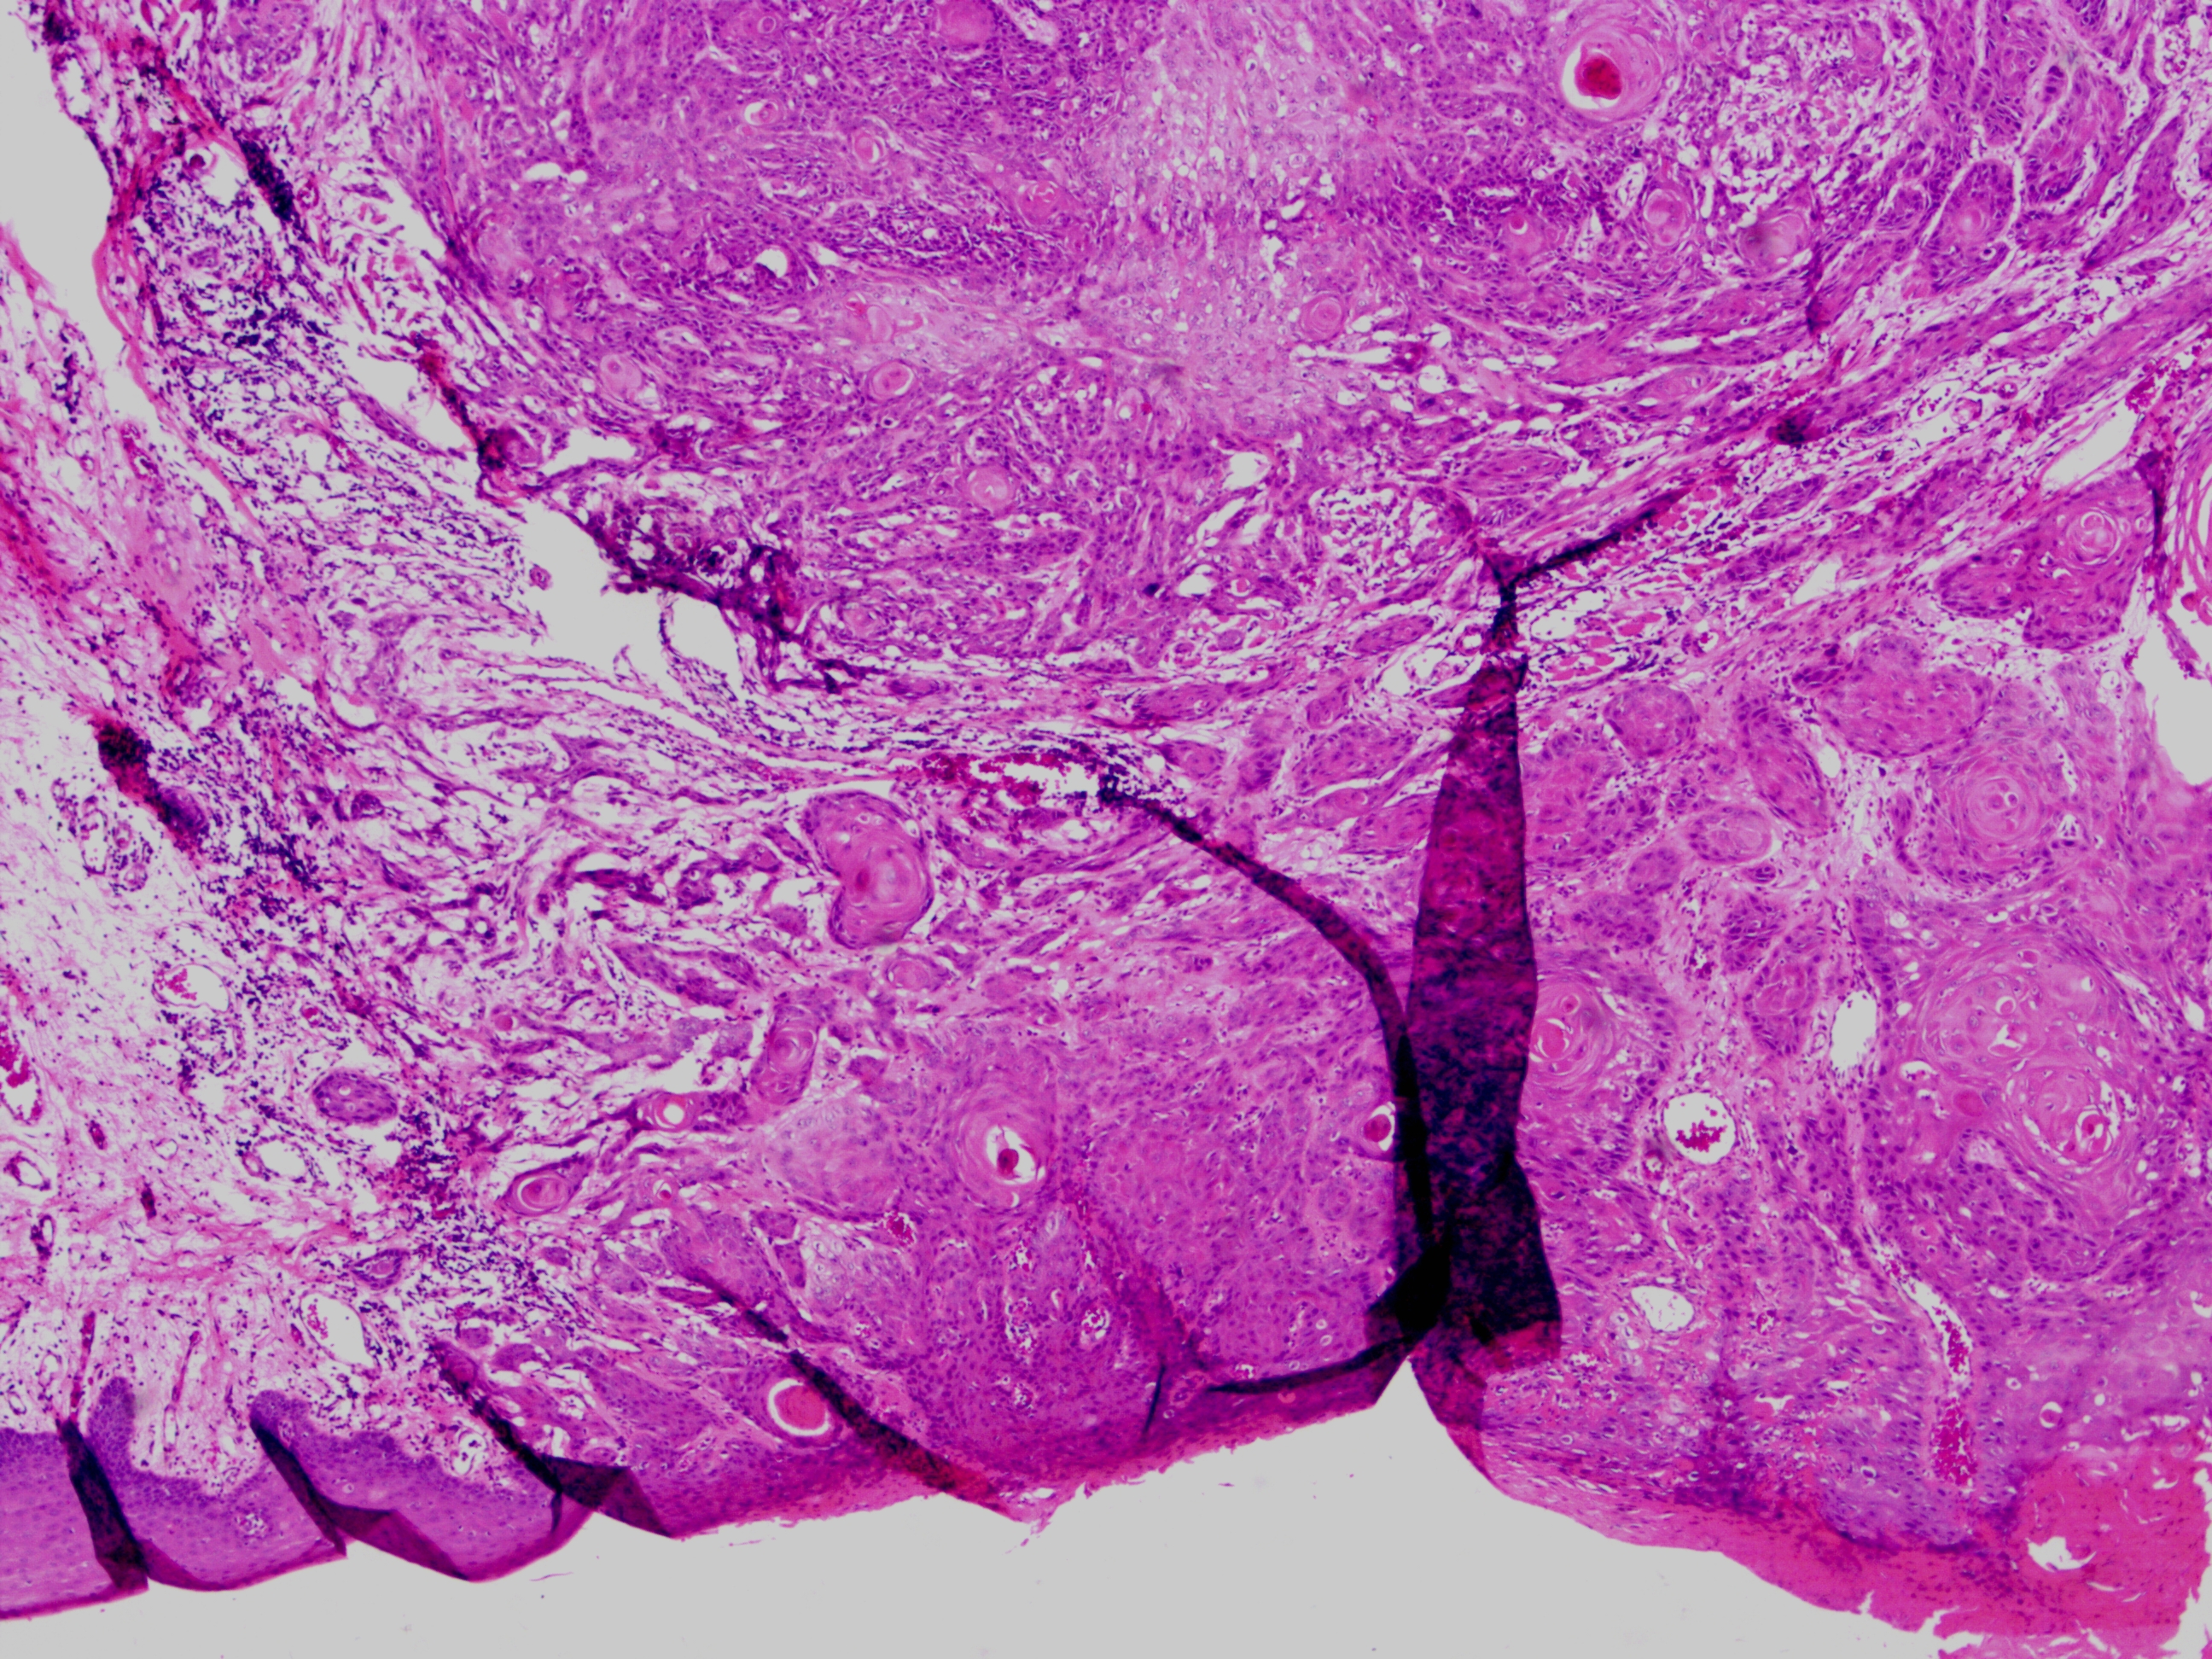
Image 1: H&E stain, ×40.
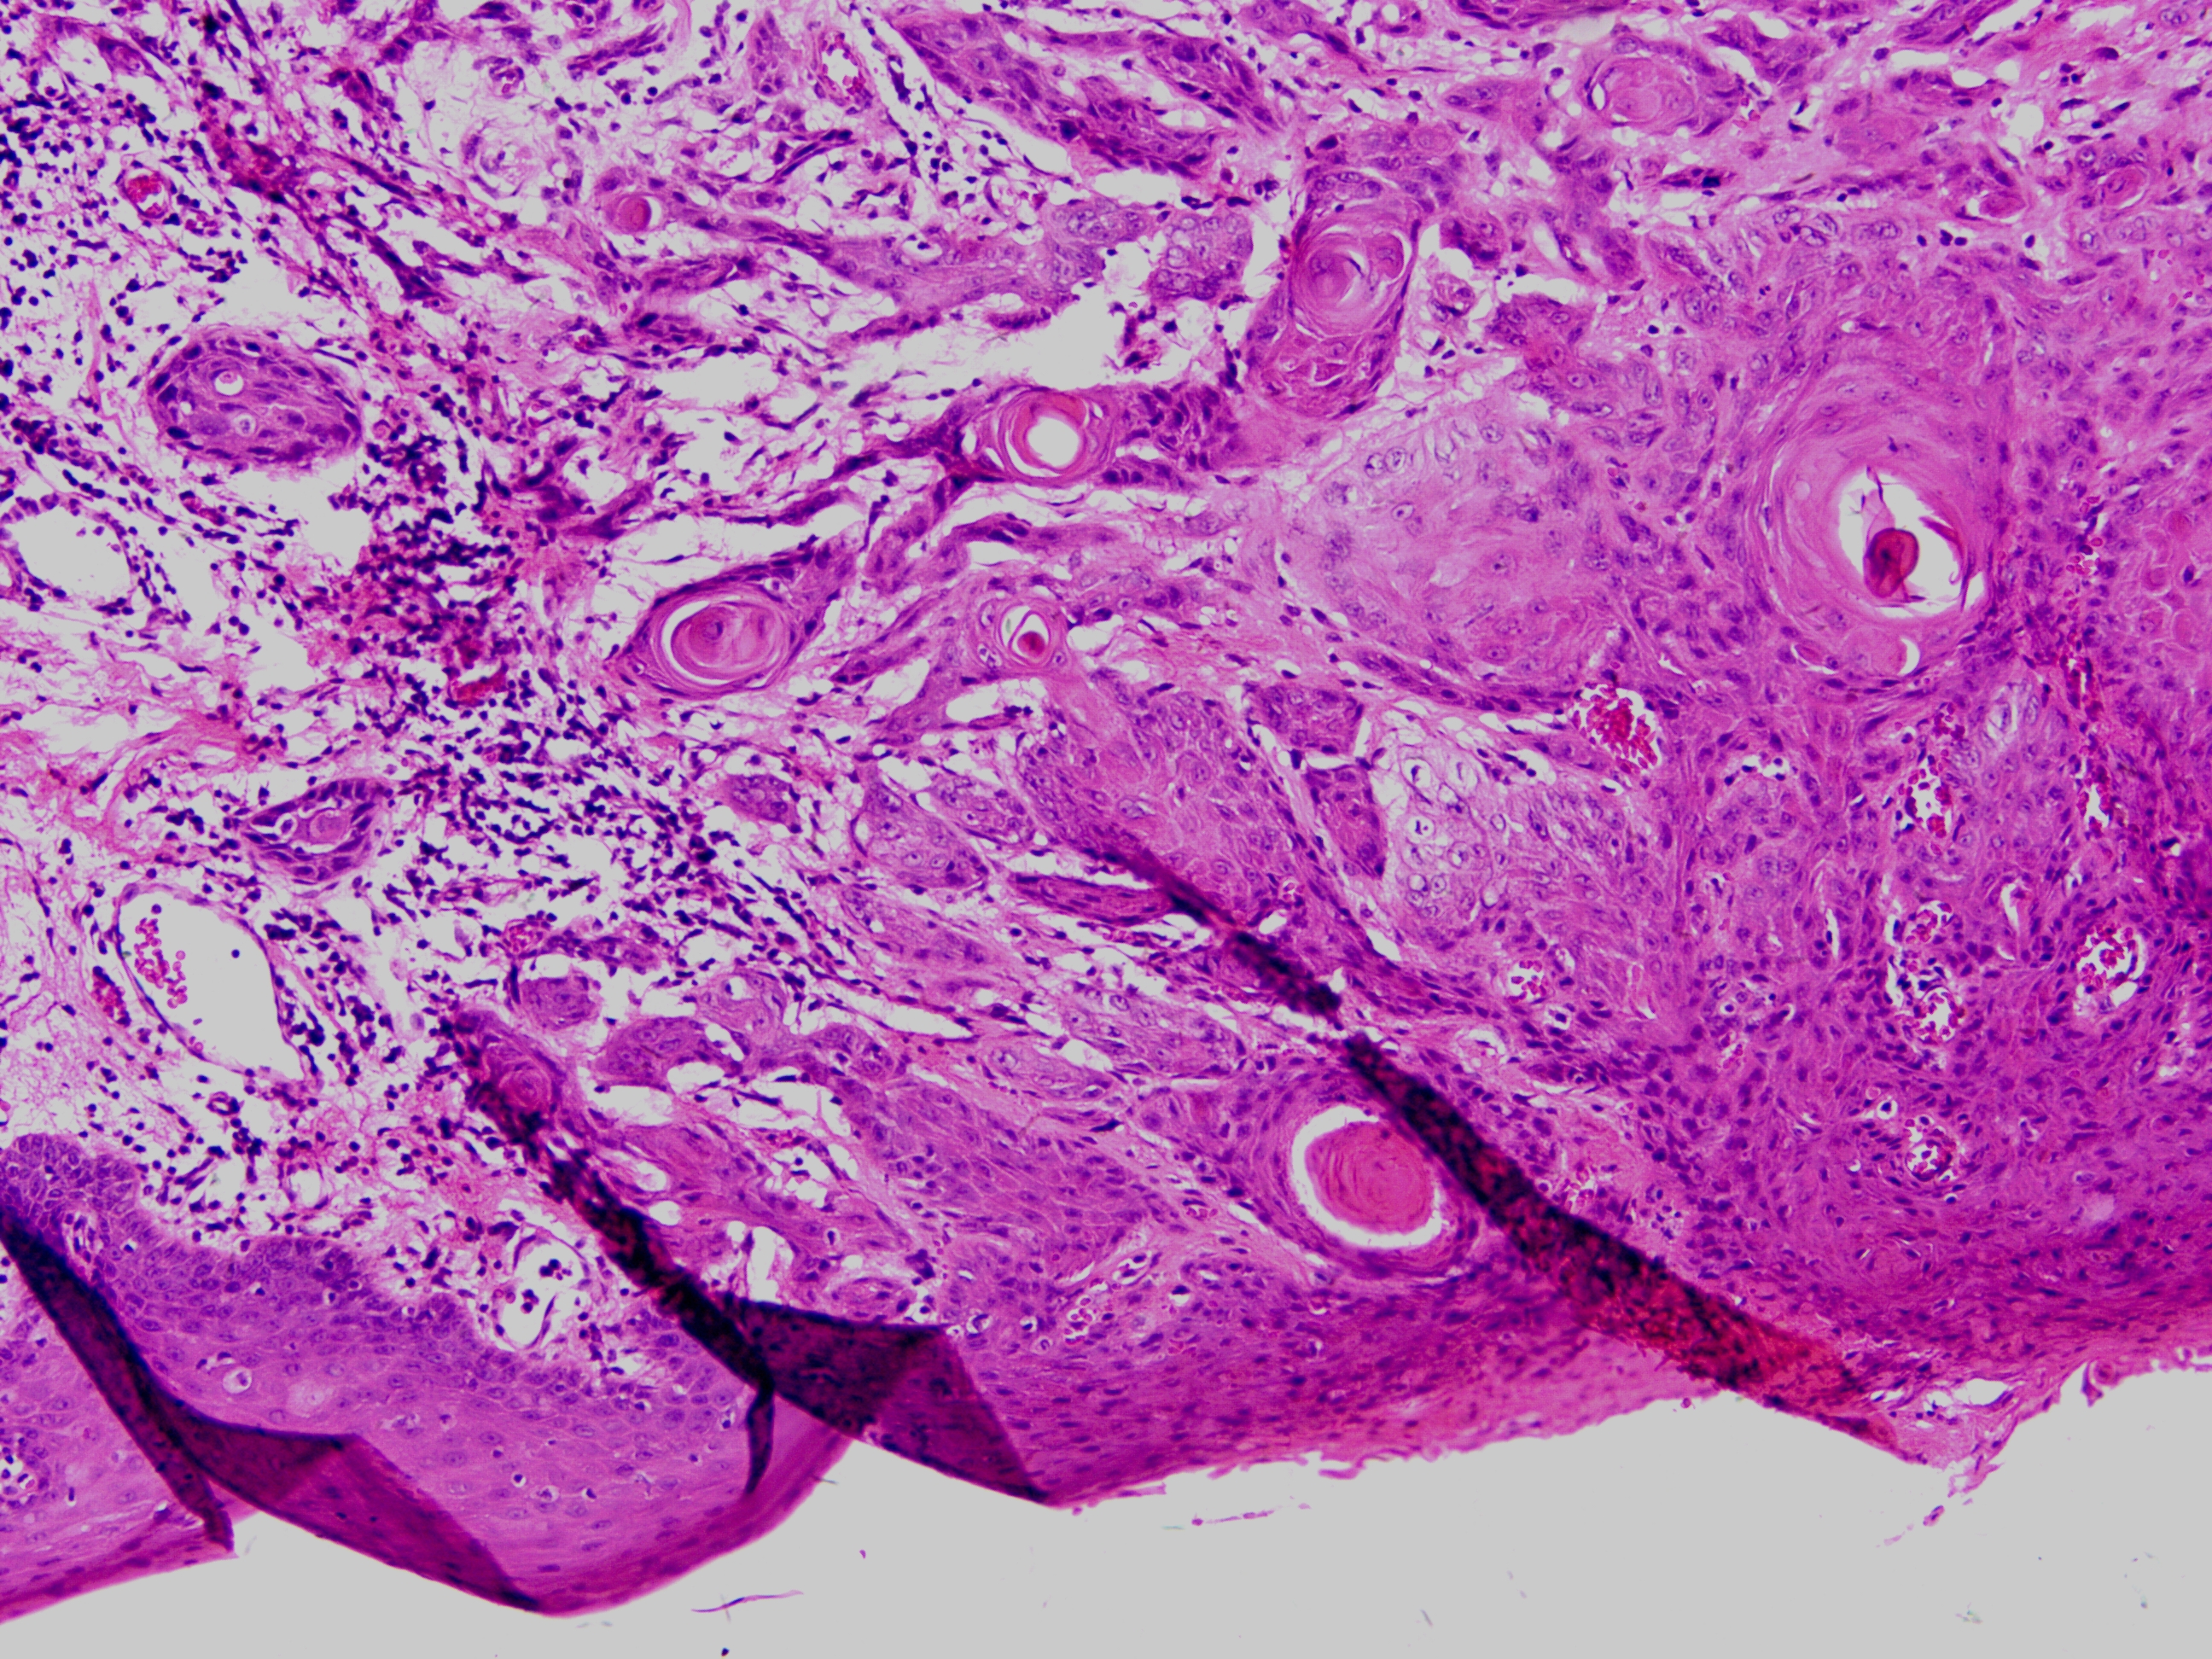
Image 2: H&E stain, ×100.
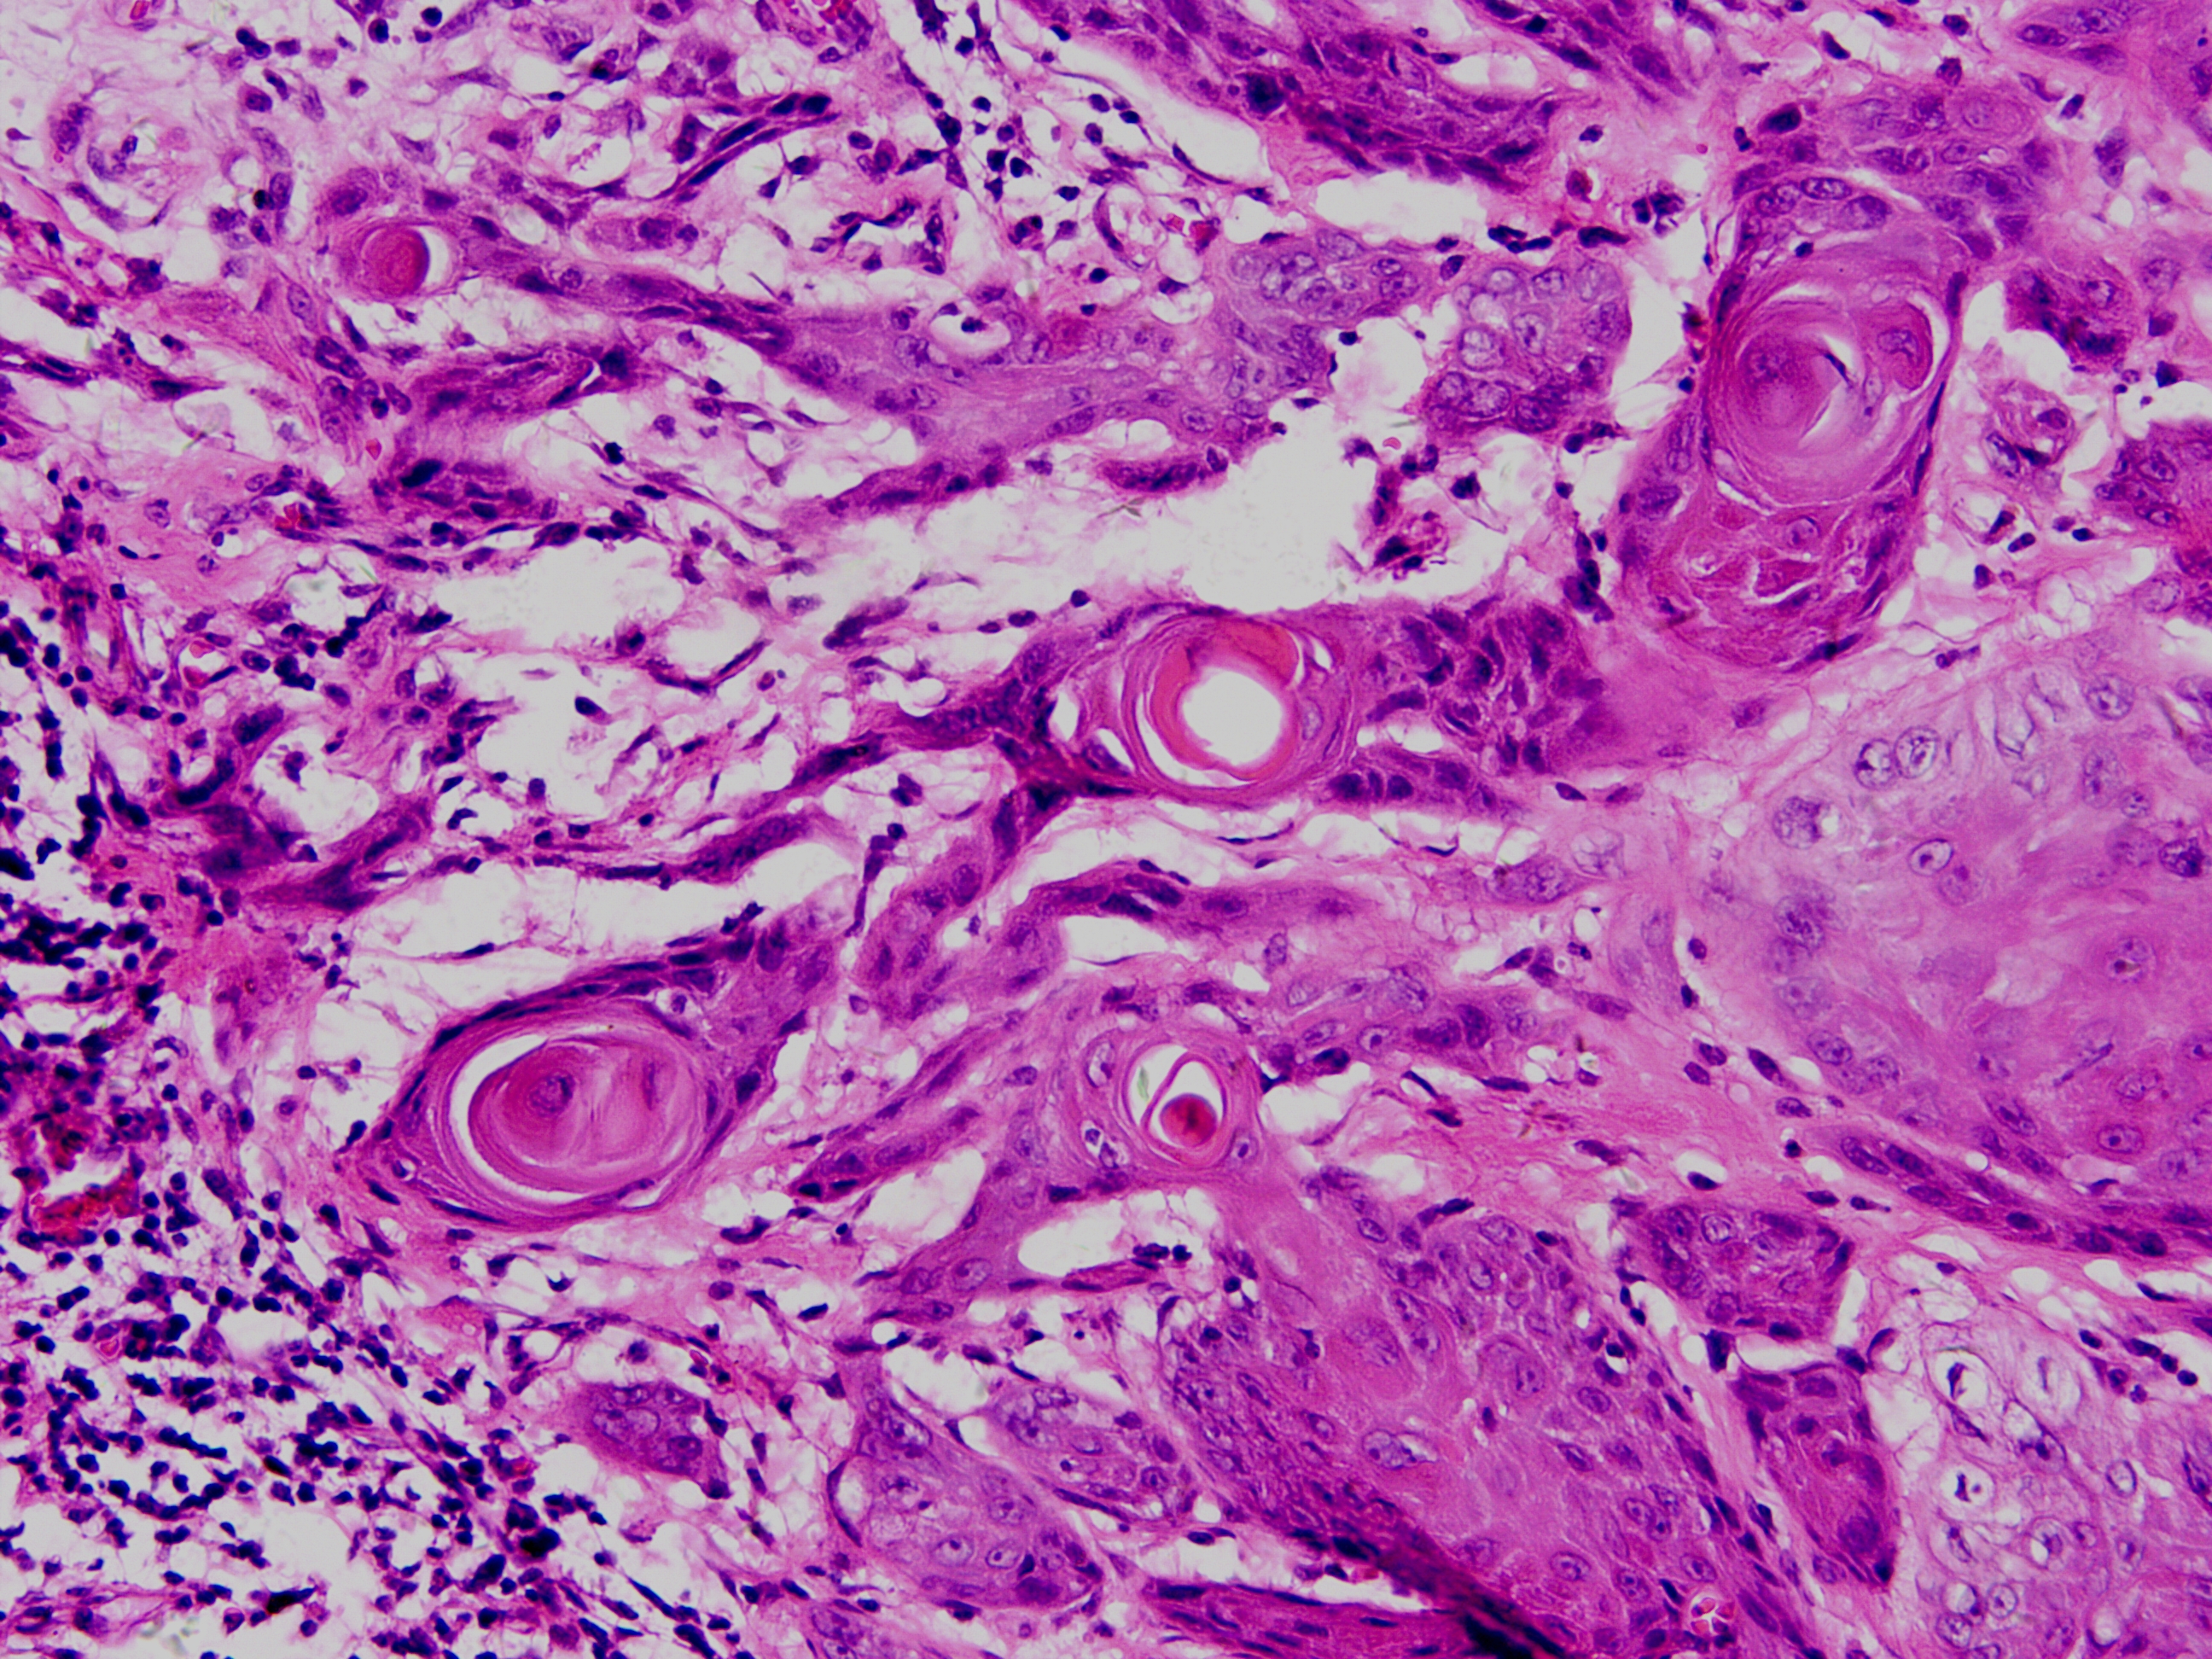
Image 3: H&E stain, ×200.
Formalin-fixed, paraffin-embedded tissue from the tongue, stained with H&E; three views of one area from the tumor.
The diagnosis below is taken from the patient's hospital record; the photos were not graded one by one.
The diagnosis is squamous cell carcinoma, moderately differentiated.